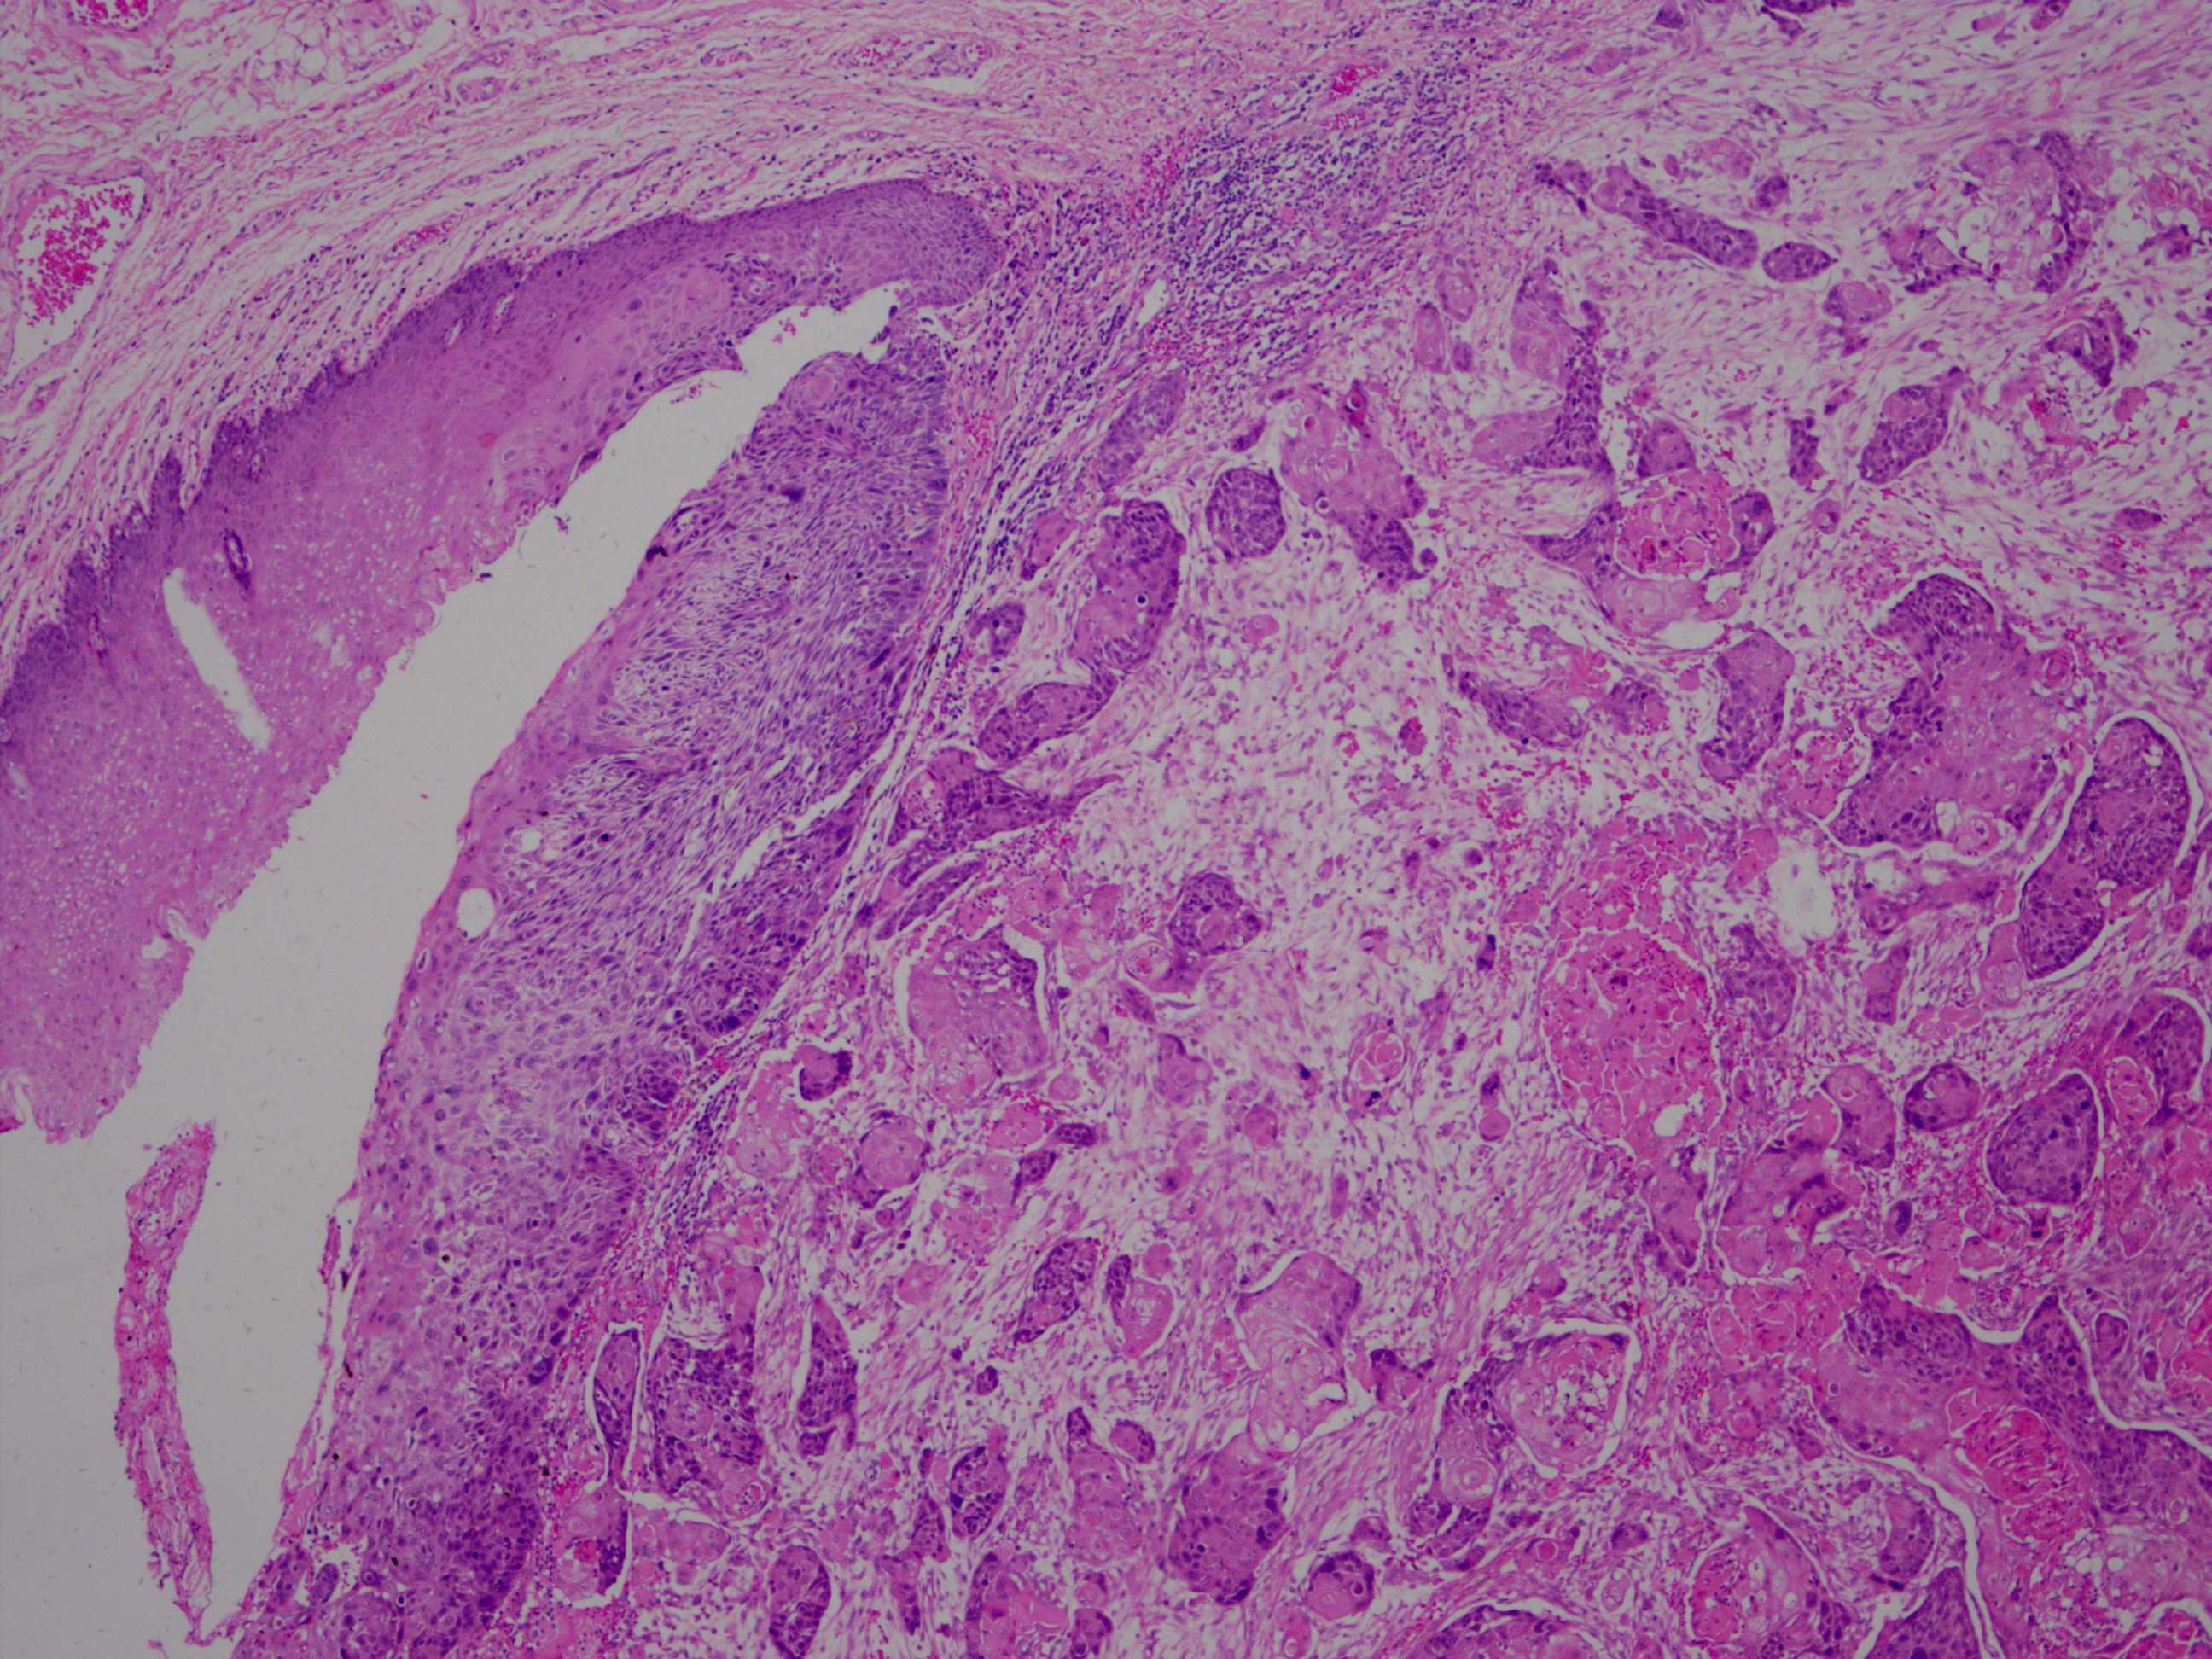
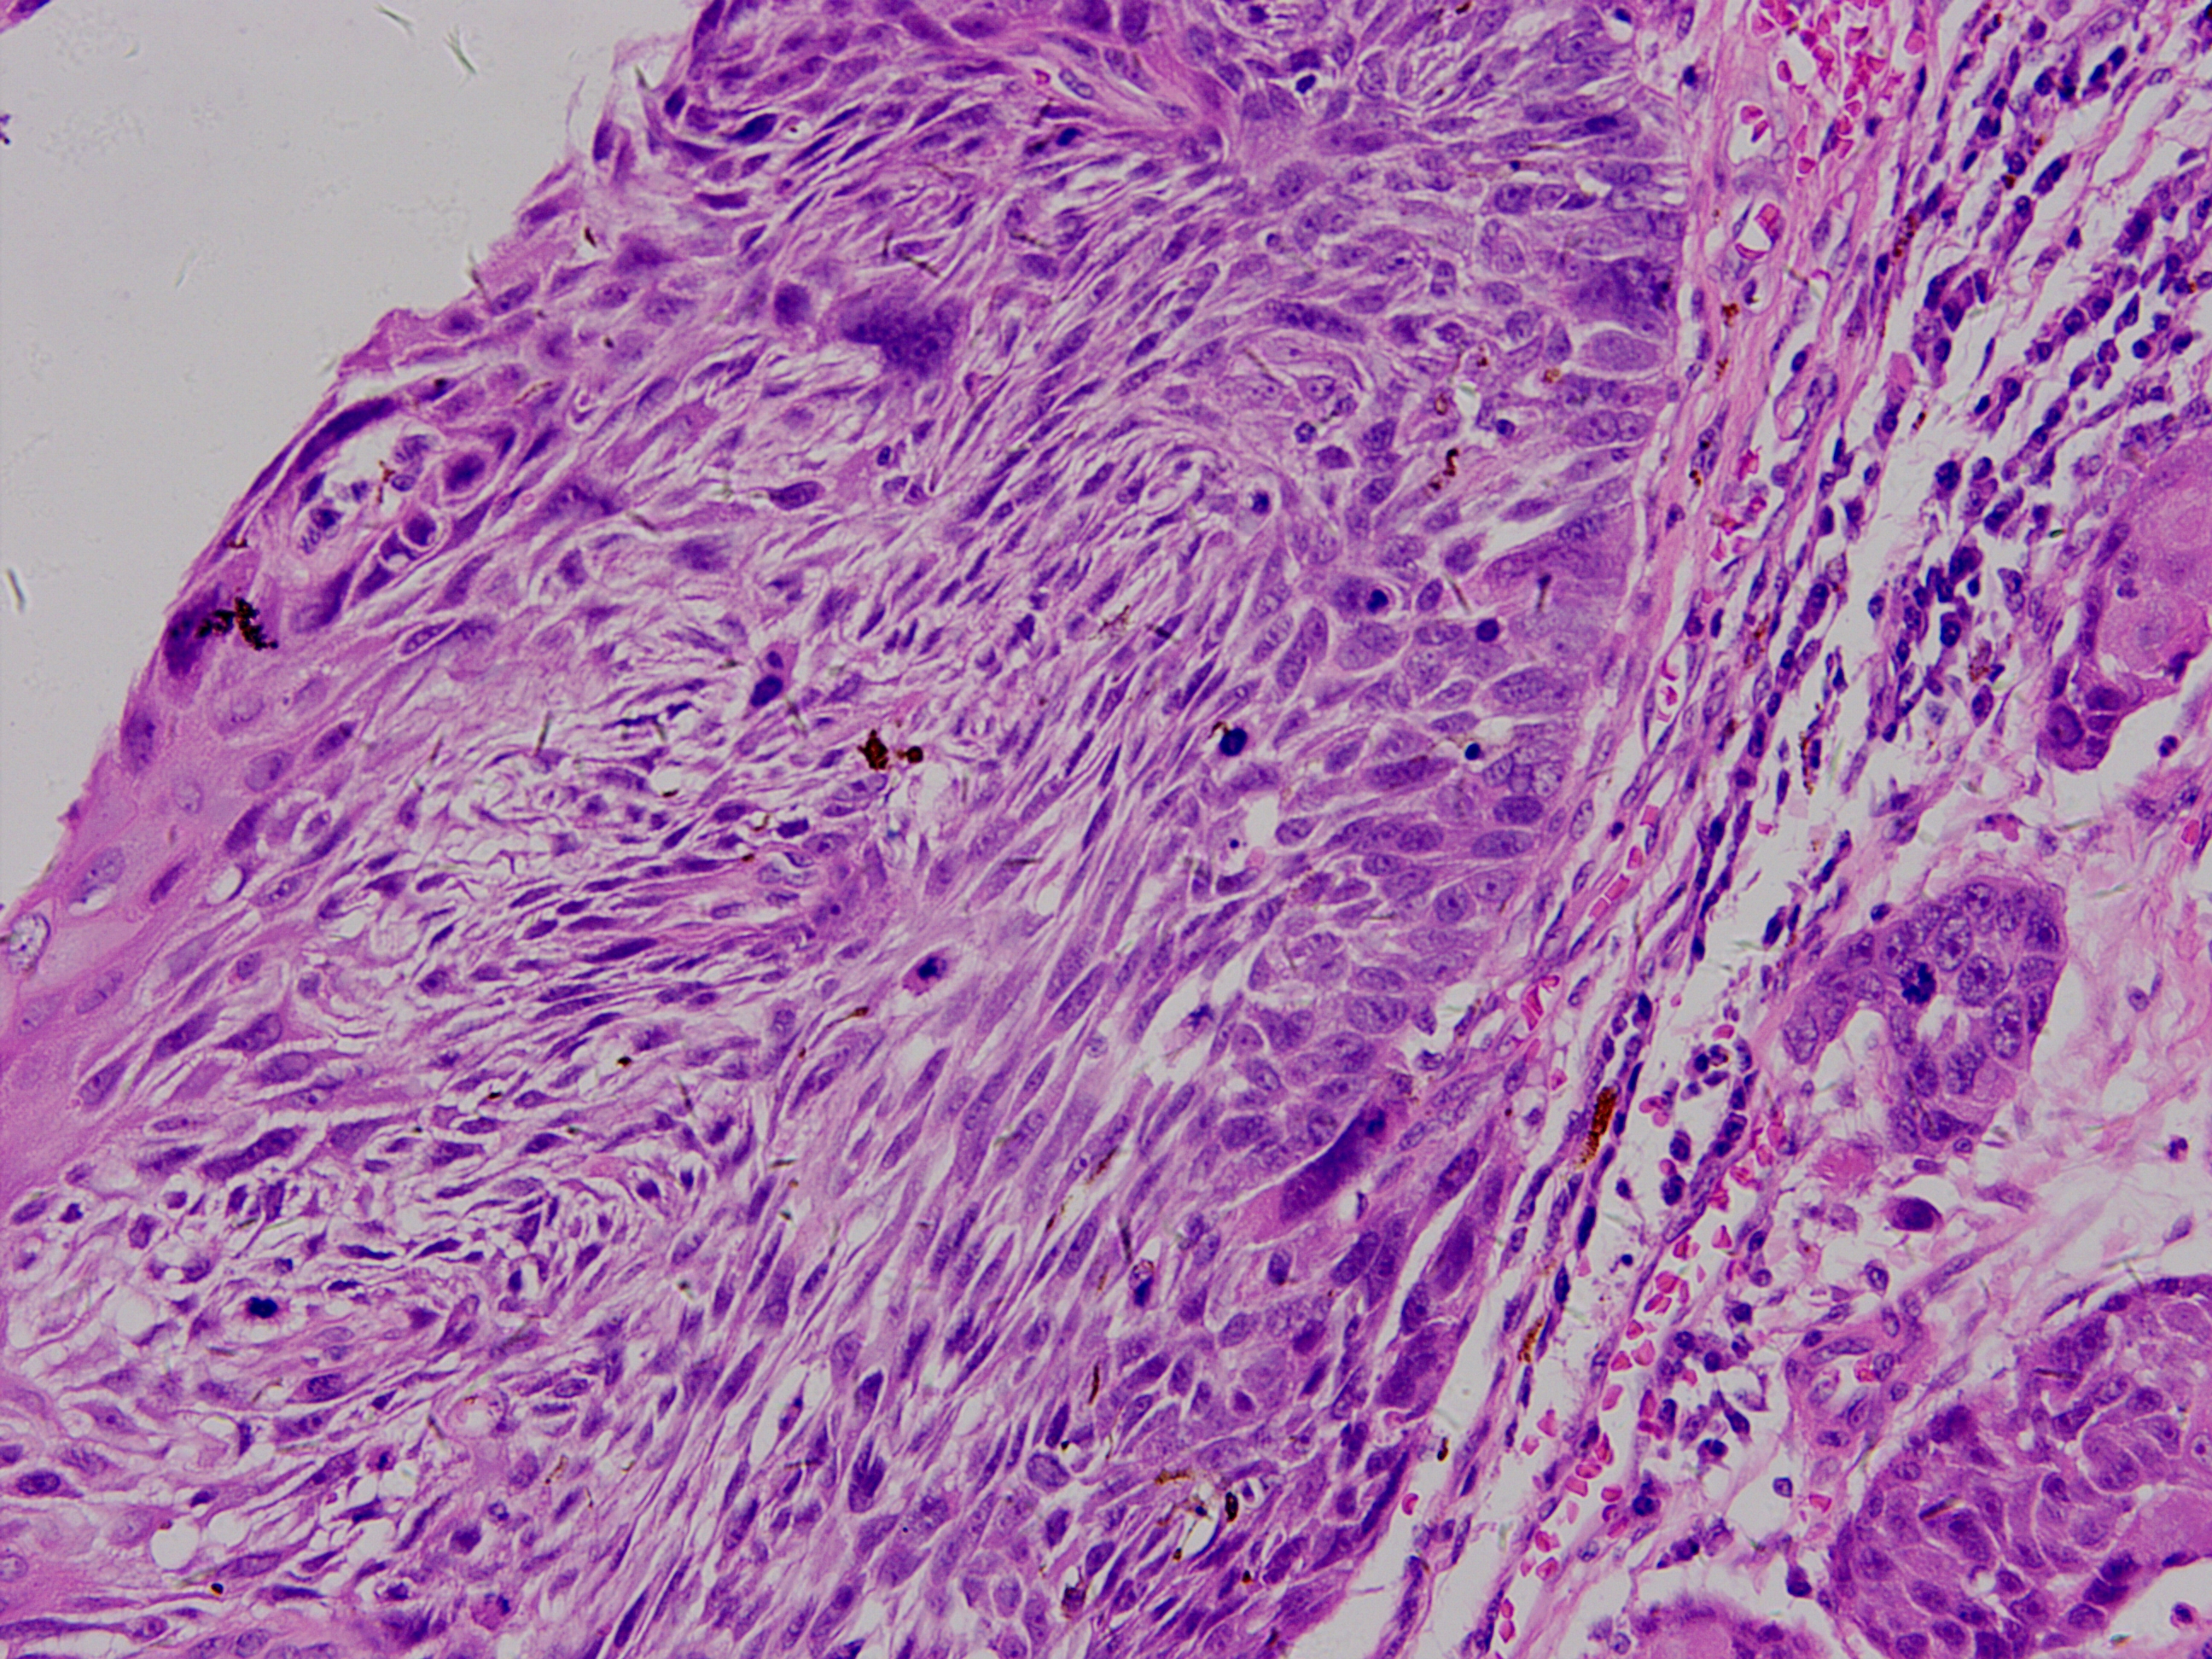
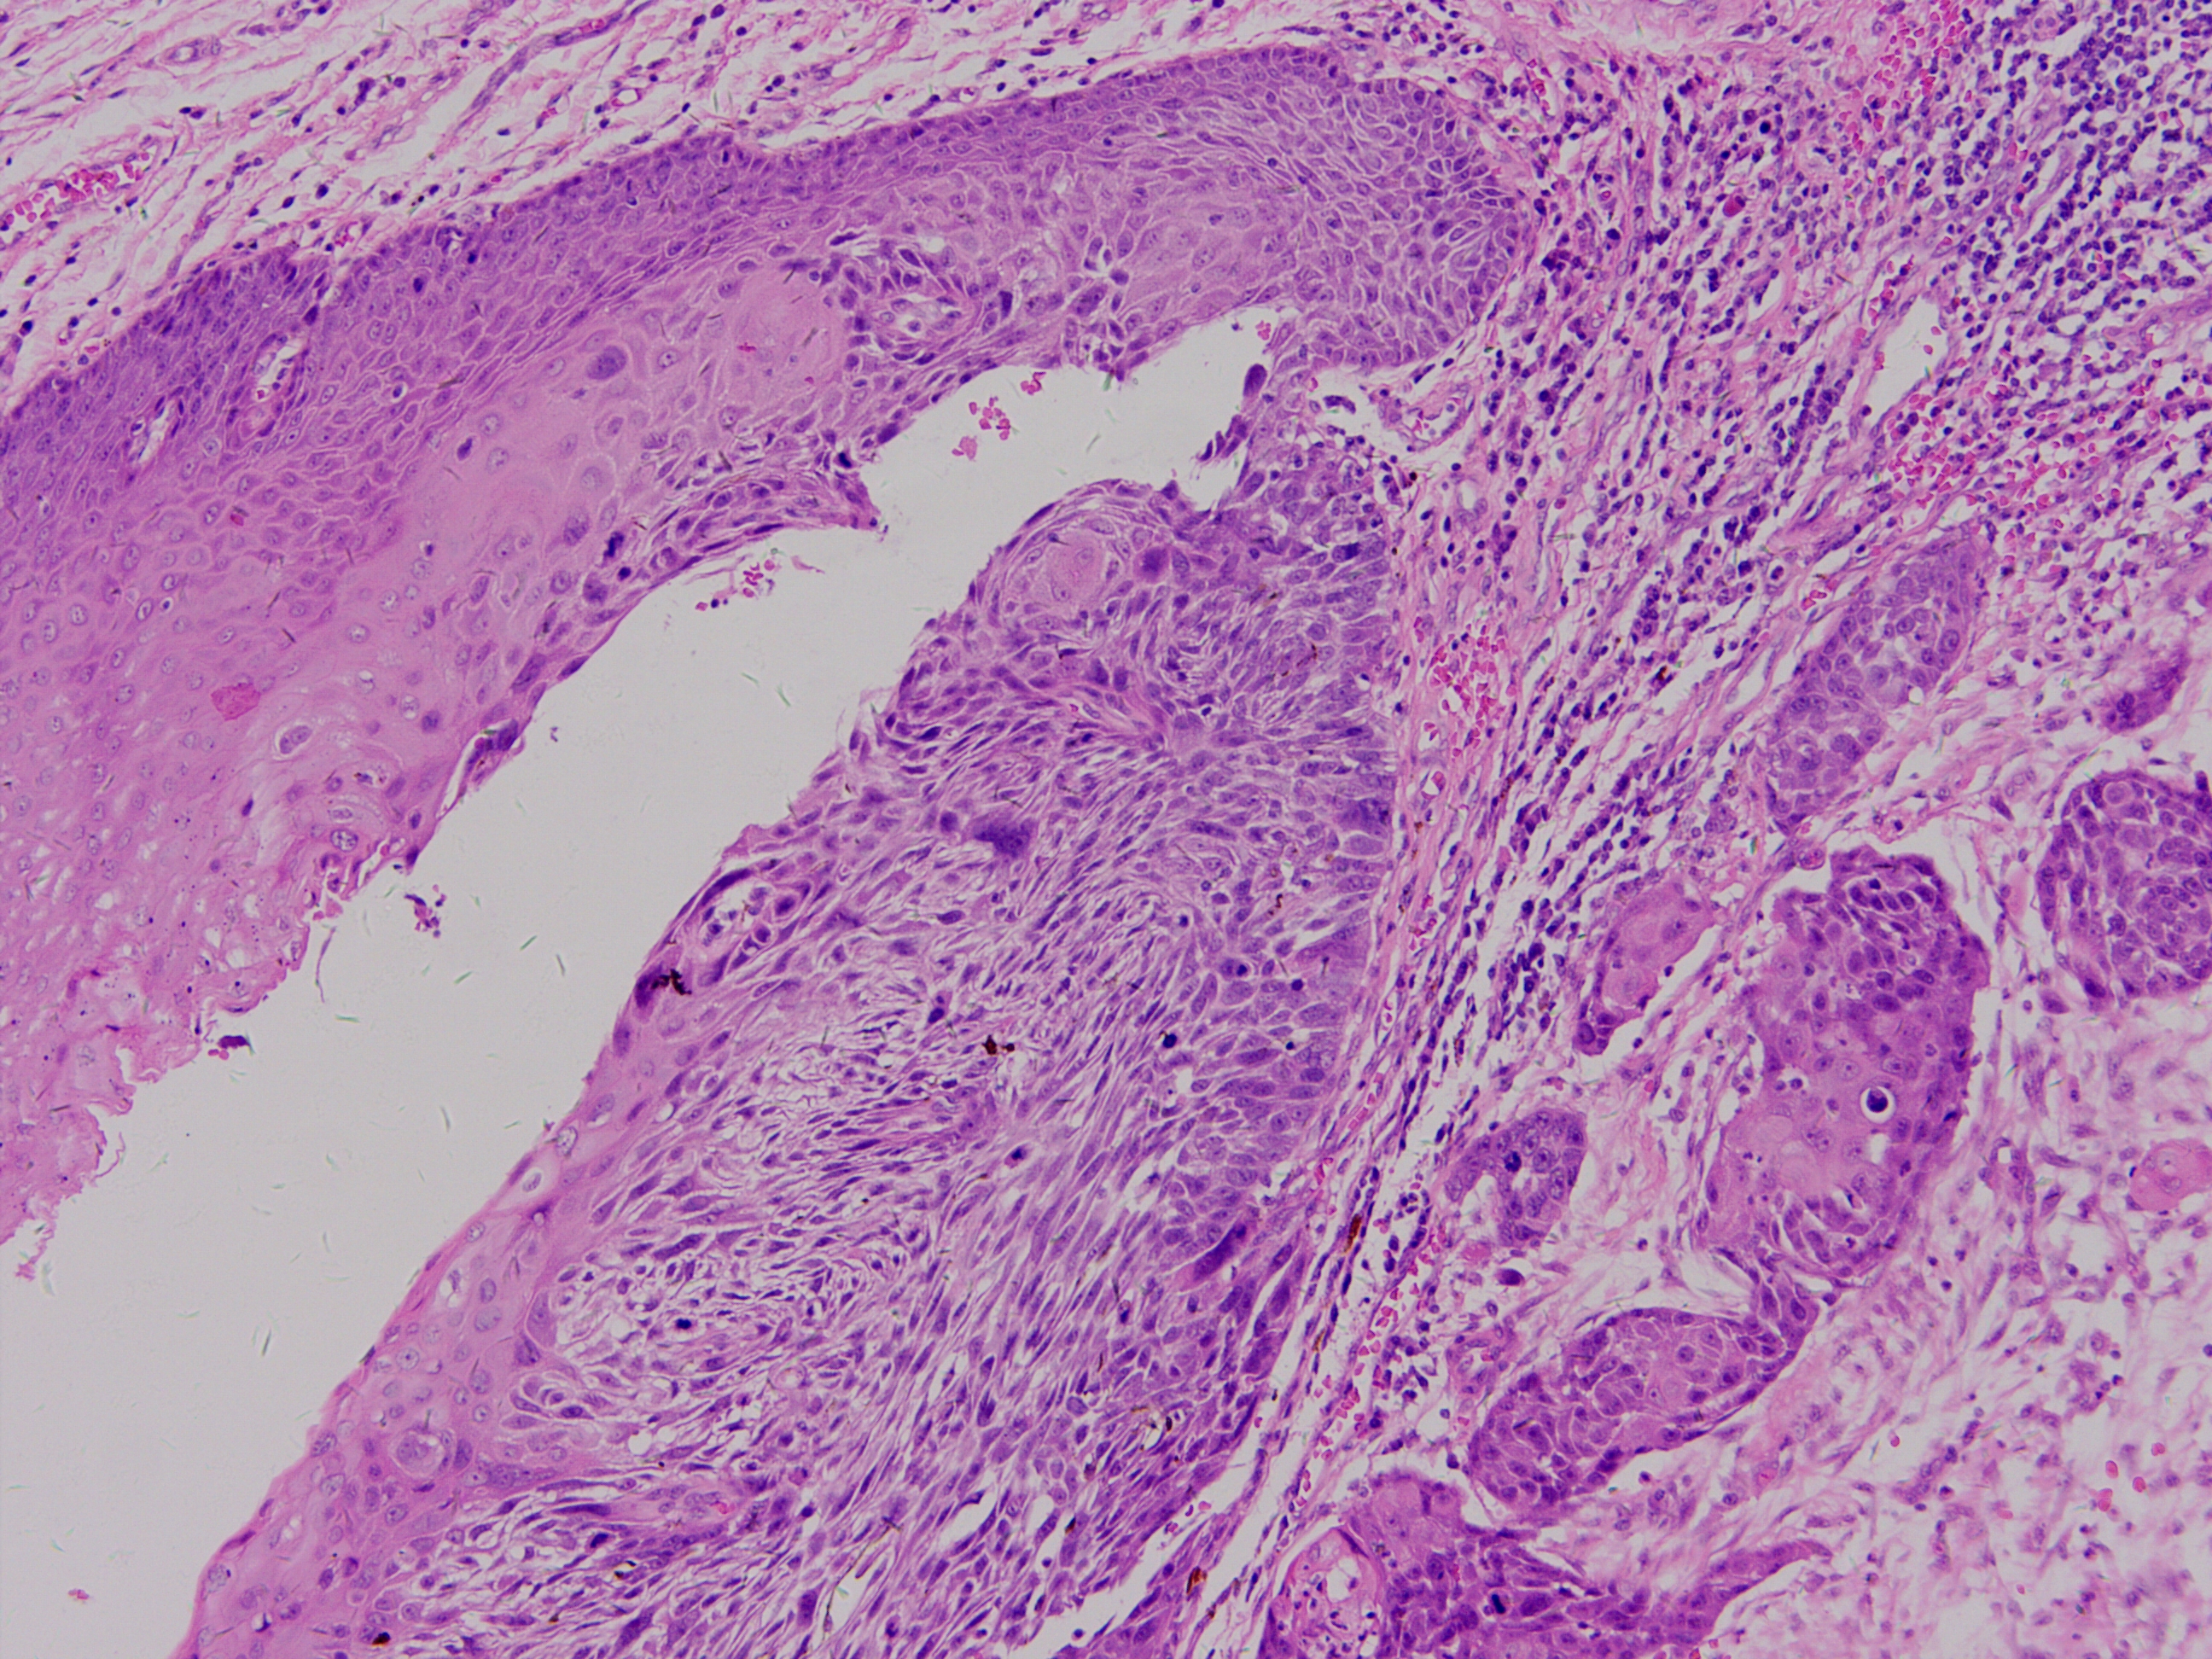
Hematoxylin and eosin section from the gingiva or jaw, with the lesion photographed through the microscope at total magnifications of 40×, 200× and 100×, in that order.
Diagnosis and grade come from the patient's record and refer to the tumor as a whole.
Diagnosis: oral squamous cell carcinoma
Tumor differentiation: moderately differentiated